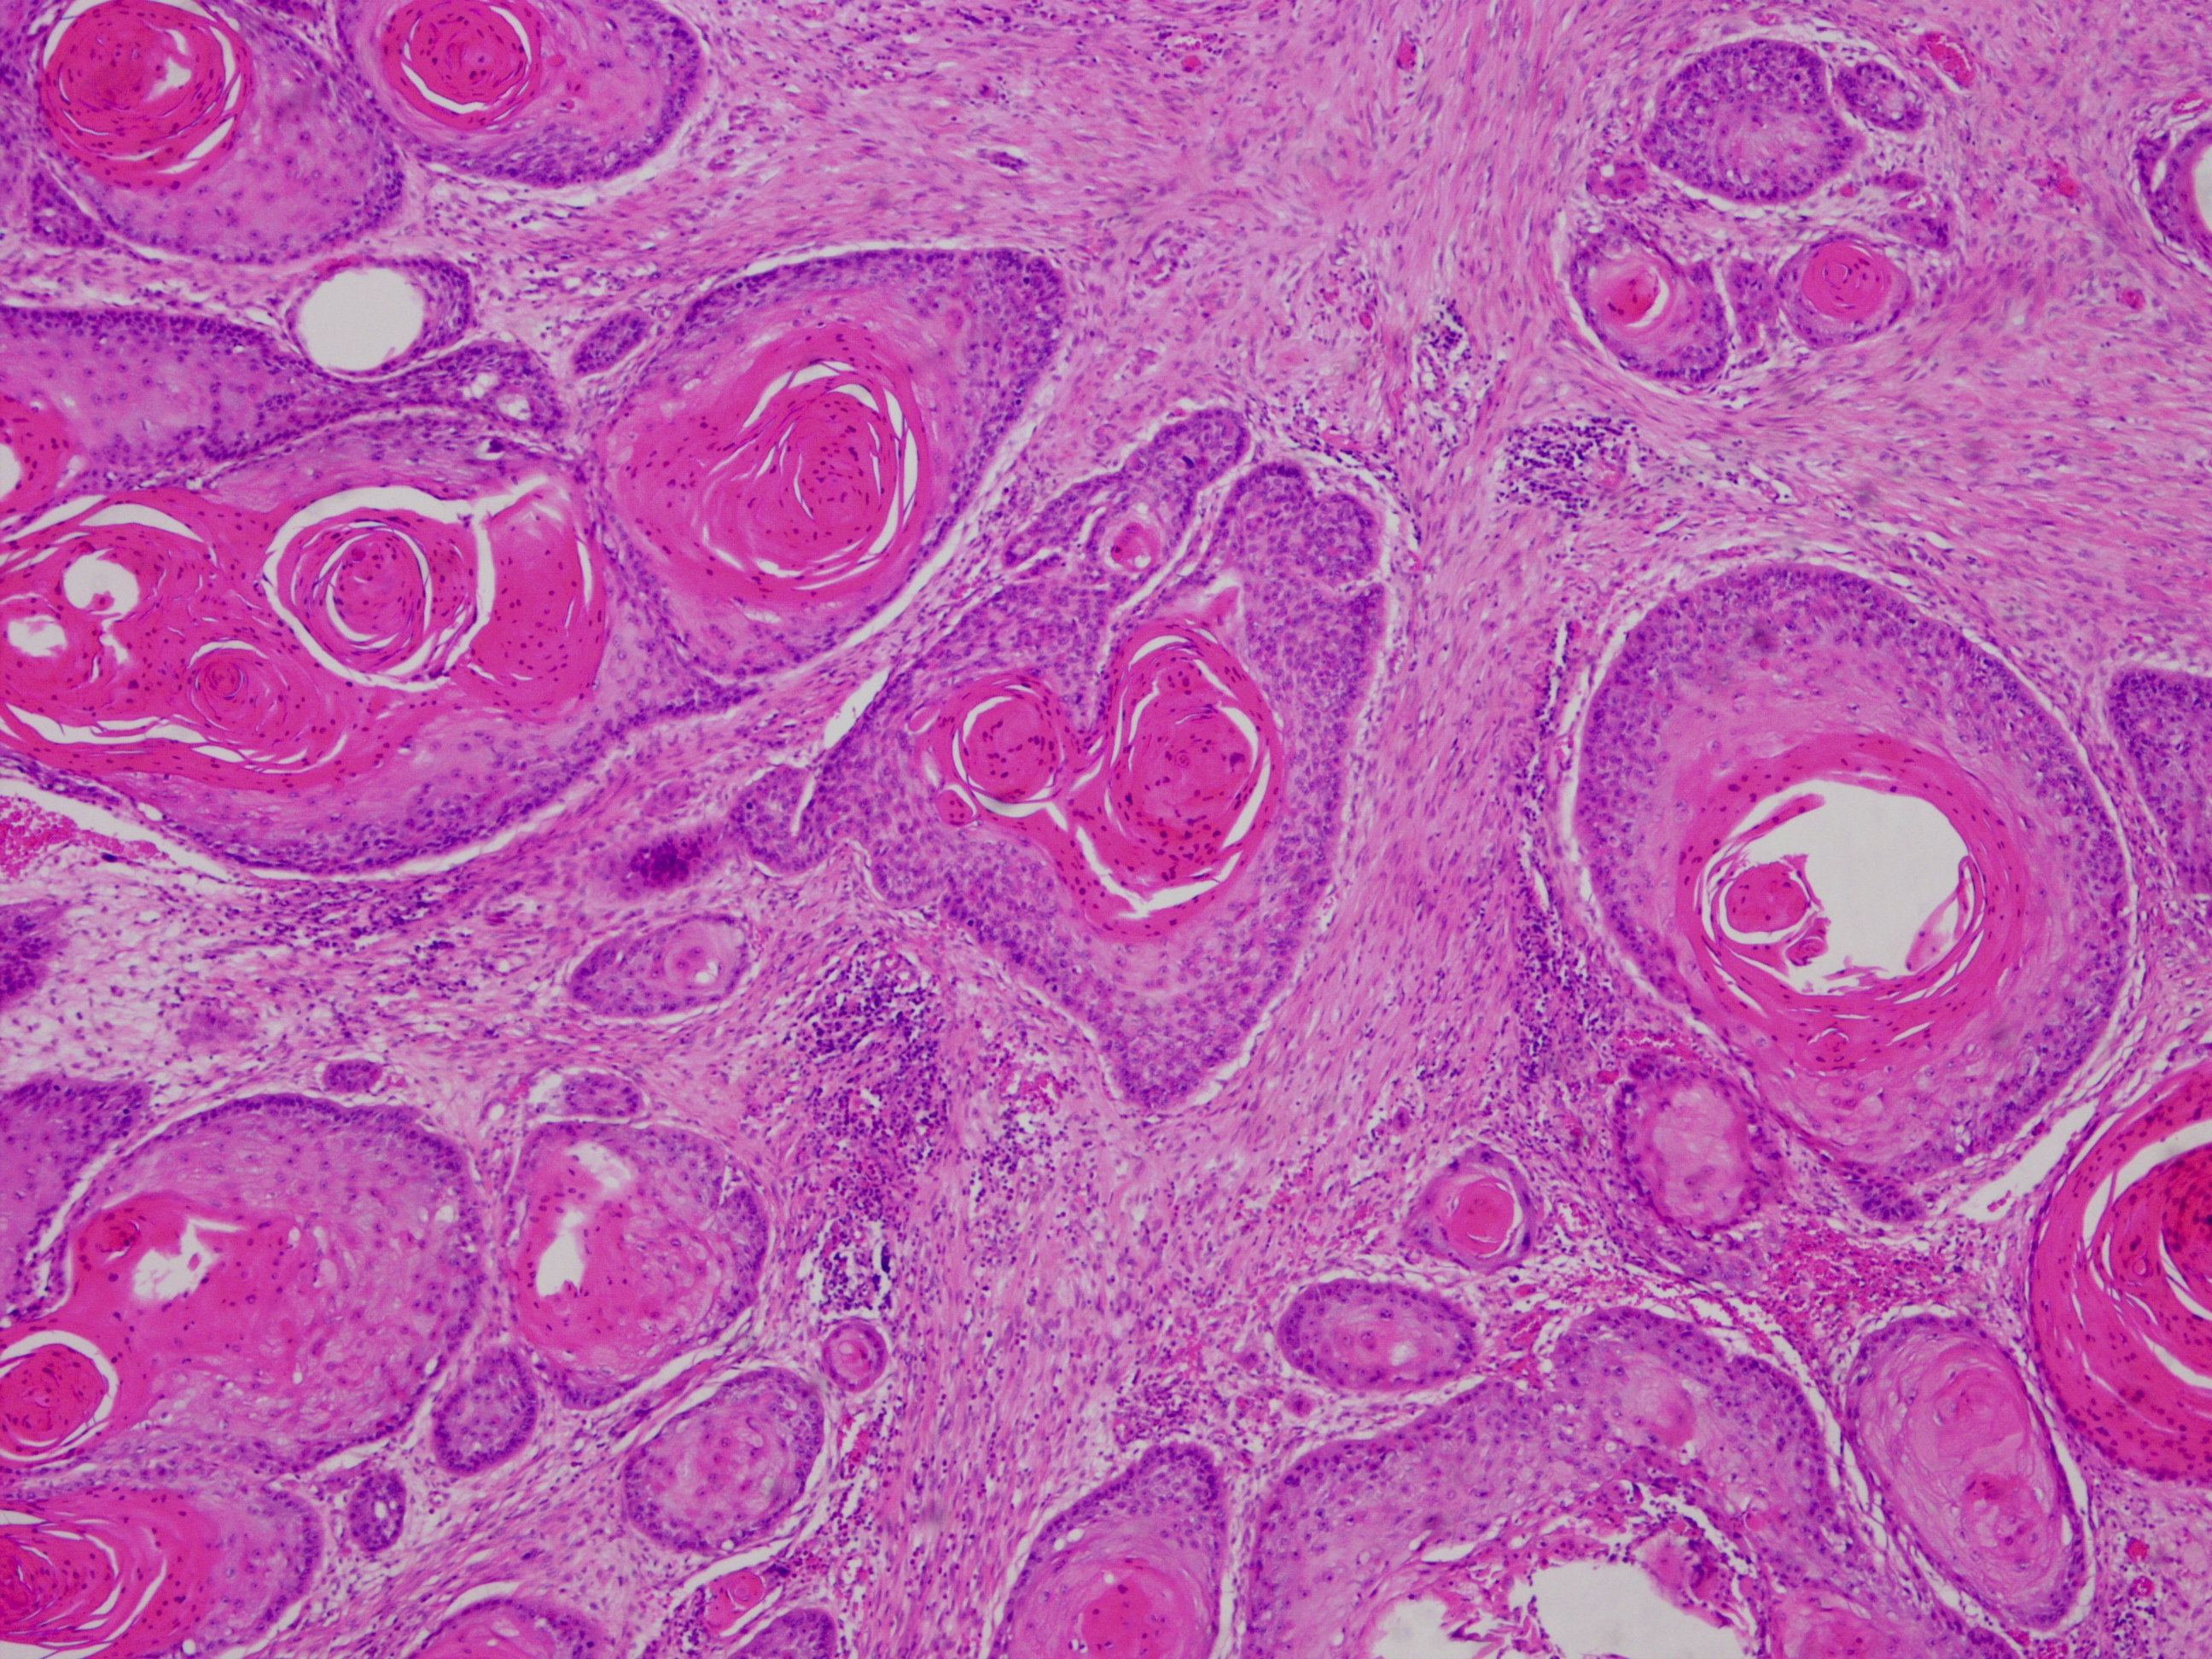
Image 1: H&E stain, ×40.
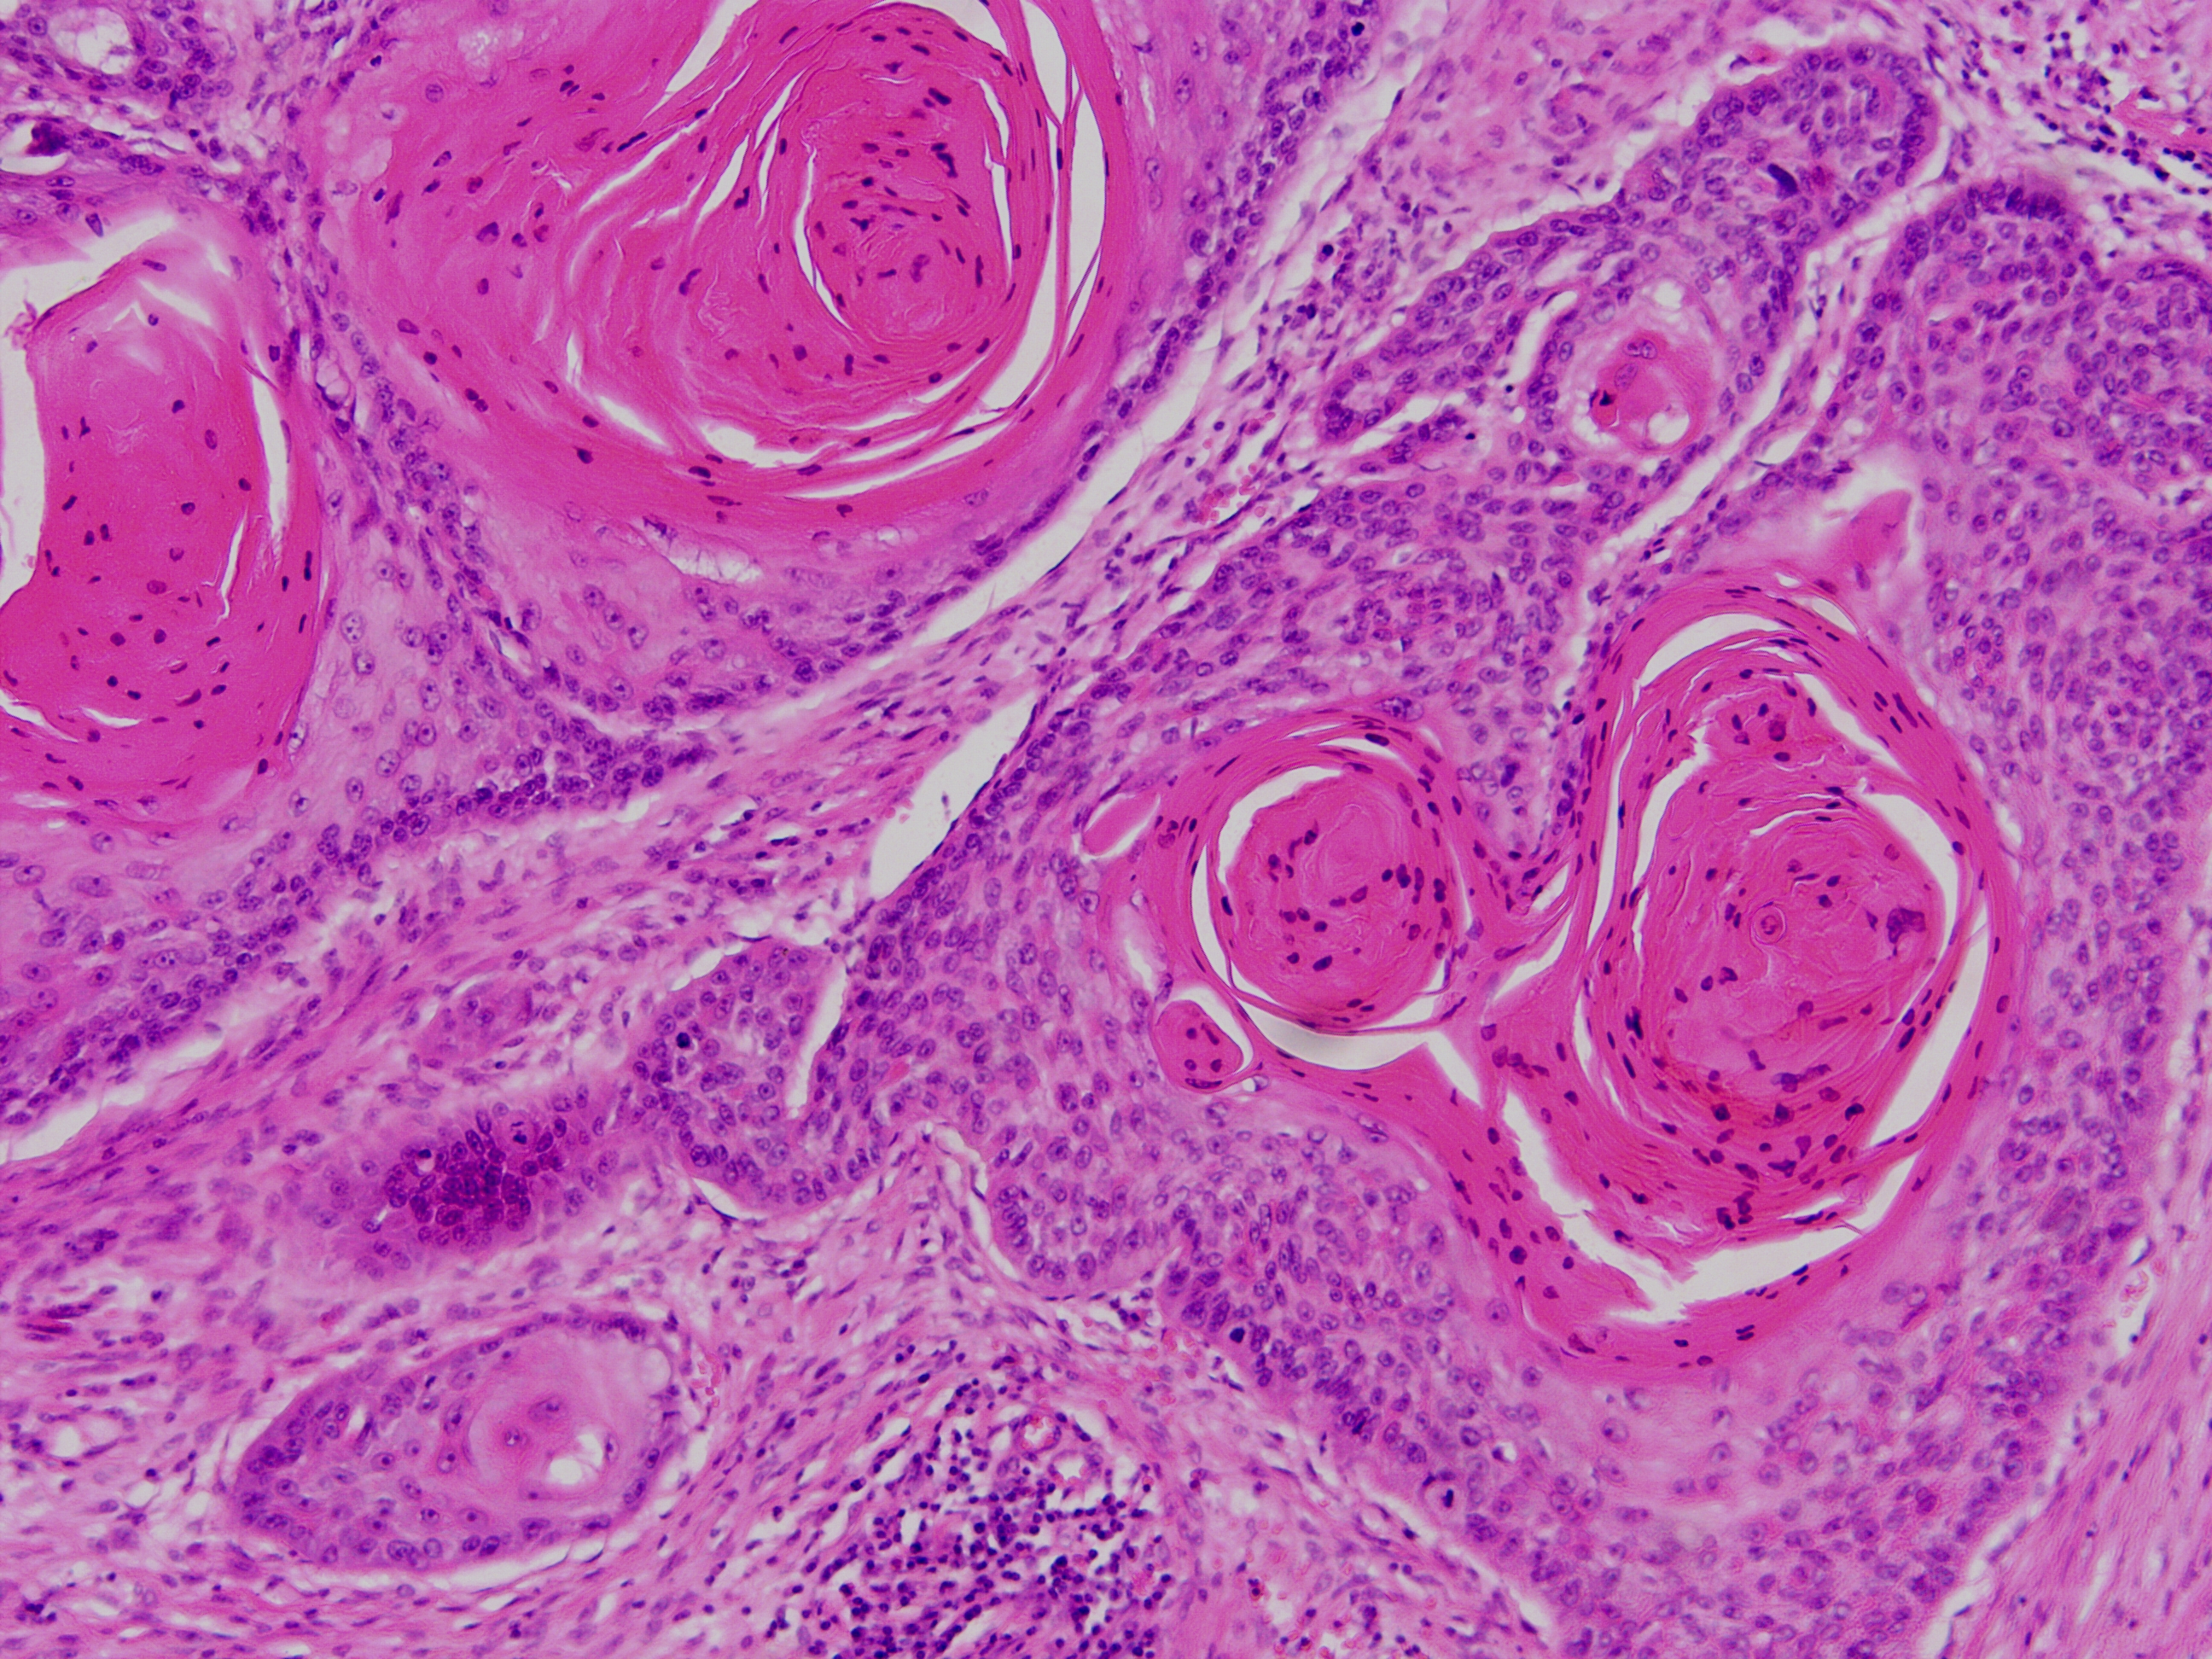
Image 2: H&E stain, ×100.
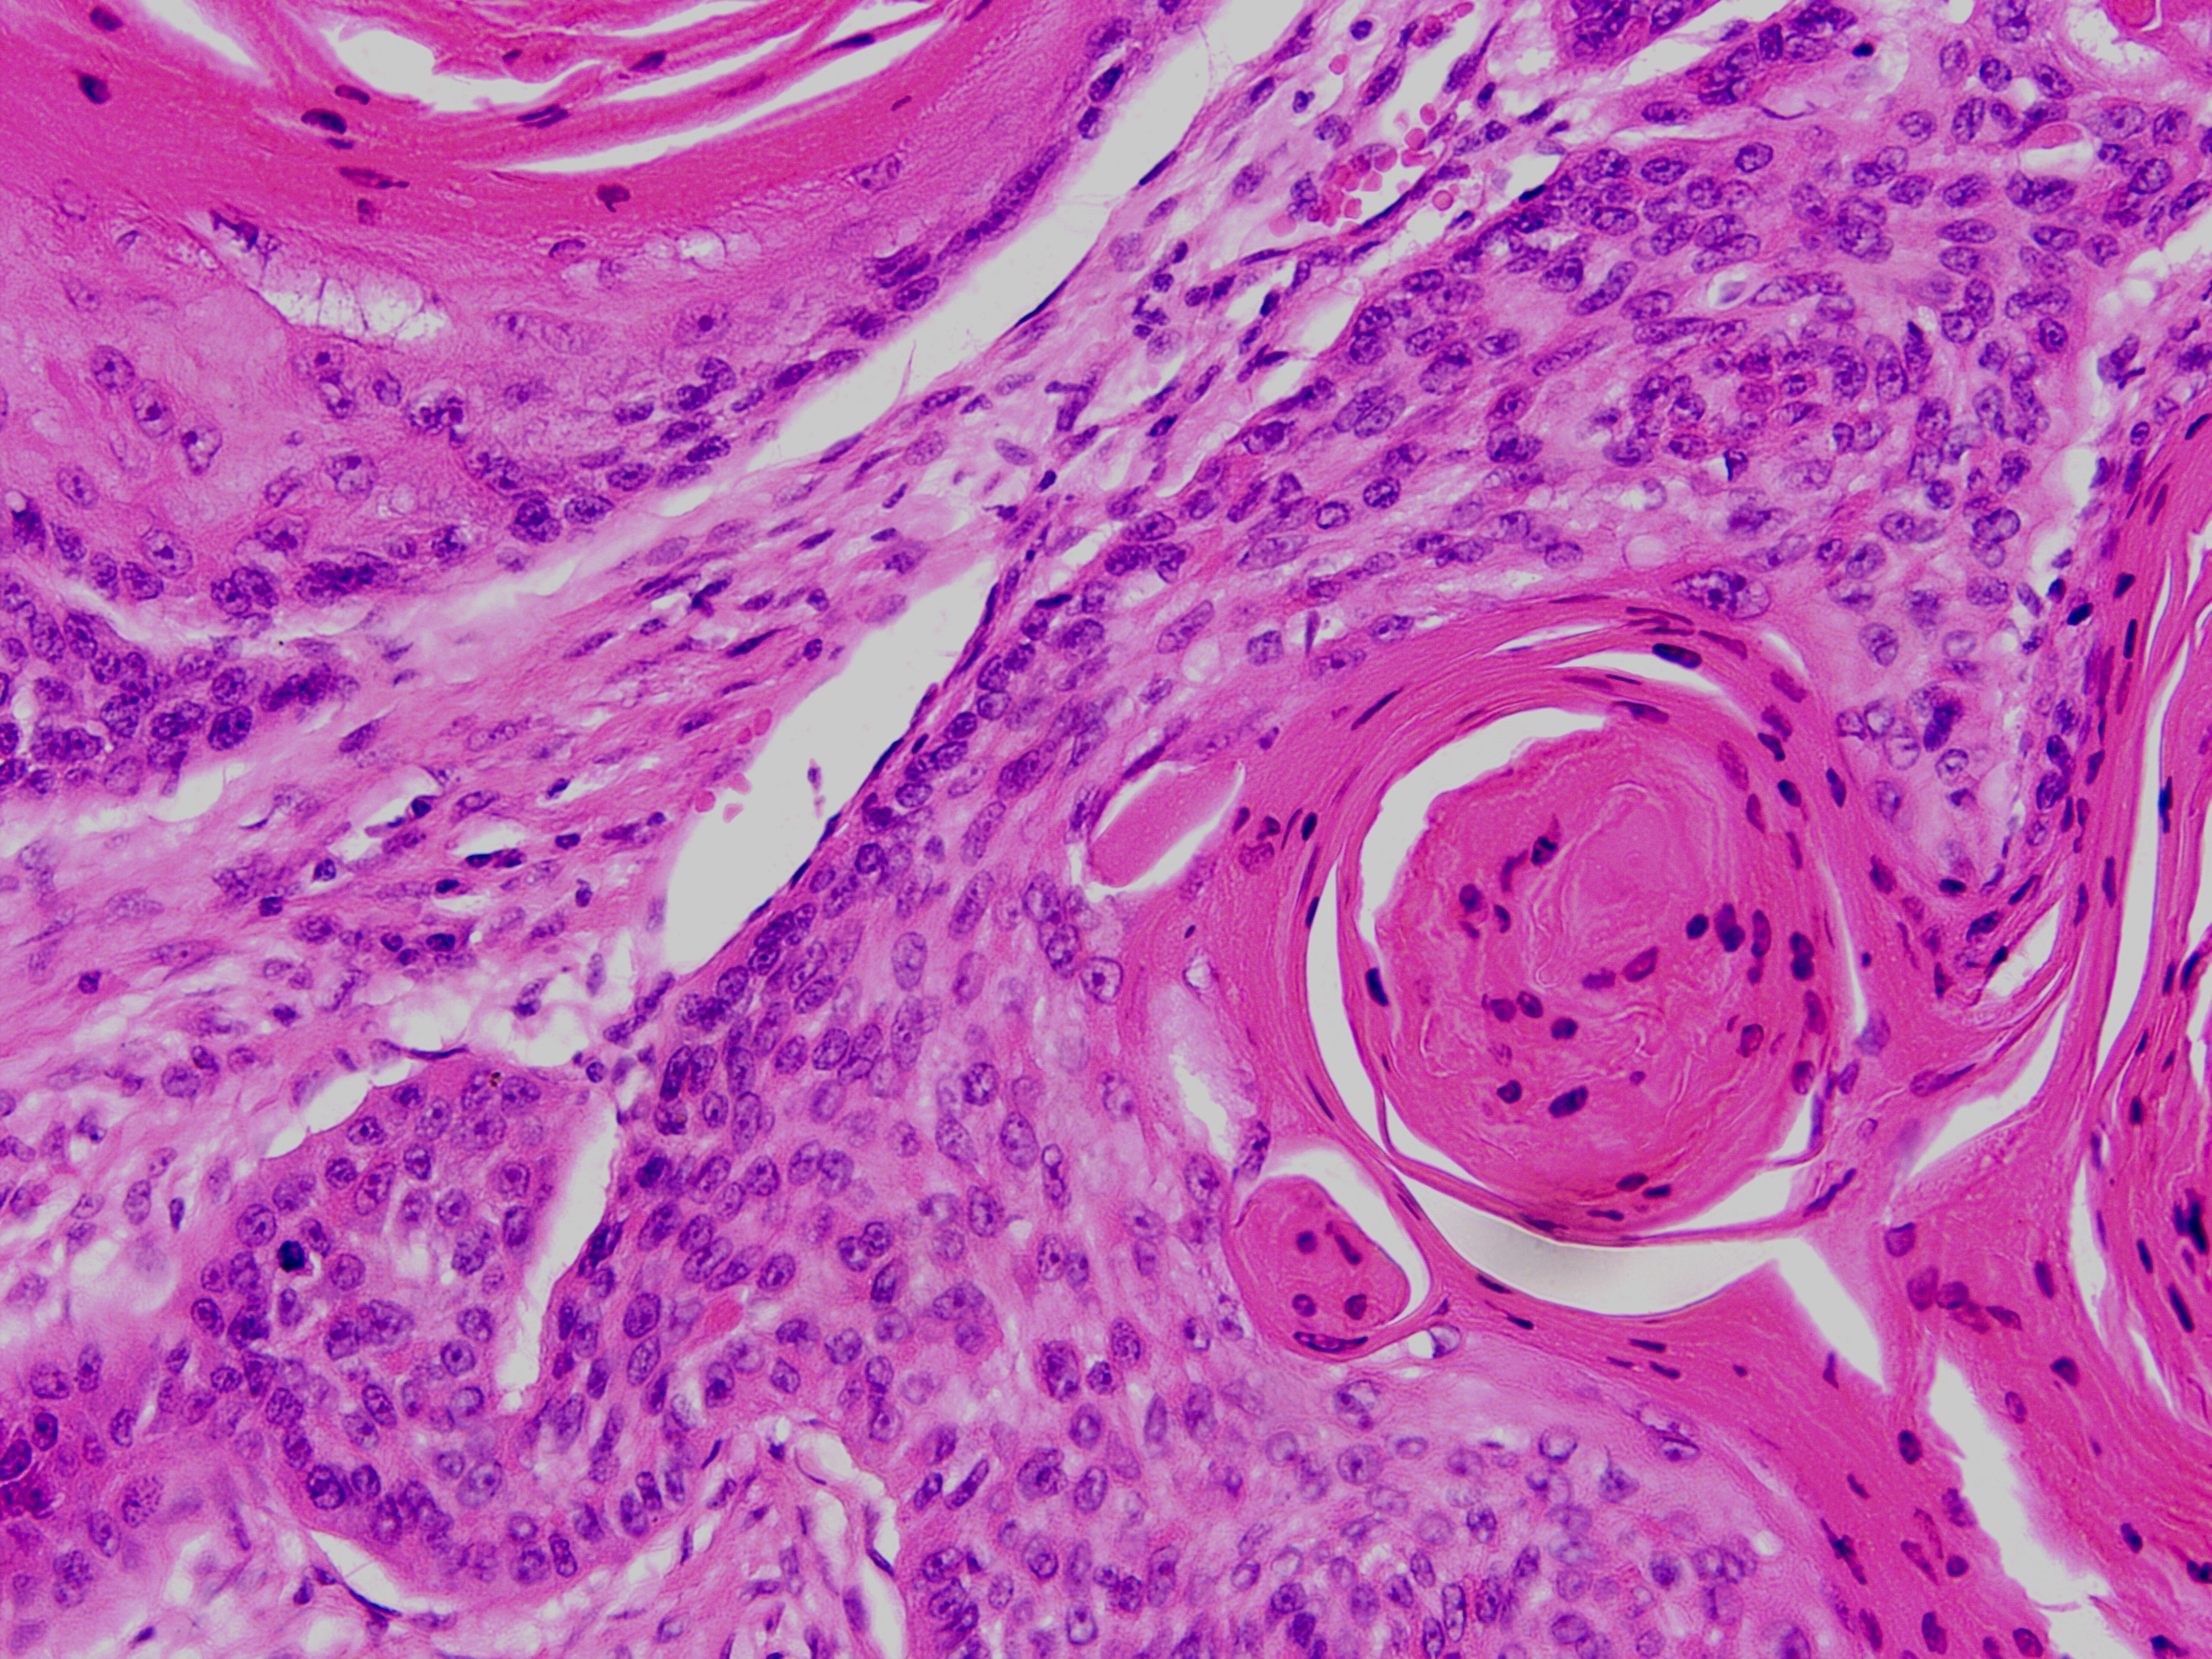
Image 3: H&E stain, ×200.
Formalin-fixed, paraffin-embedded tissue from the gingiva or jaw, stained with H&E; three views of one area from the core of the tumor.
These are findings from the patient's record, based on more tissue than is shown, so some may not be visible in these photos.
Diagnosis: squamous cell carcinoma
Differentiation: well differentiated
Vascular invasion: not noted
Perineural invasion (PNI): not noted
Metastasis to head and neck lymph nodes: noted
Resection margin: negative